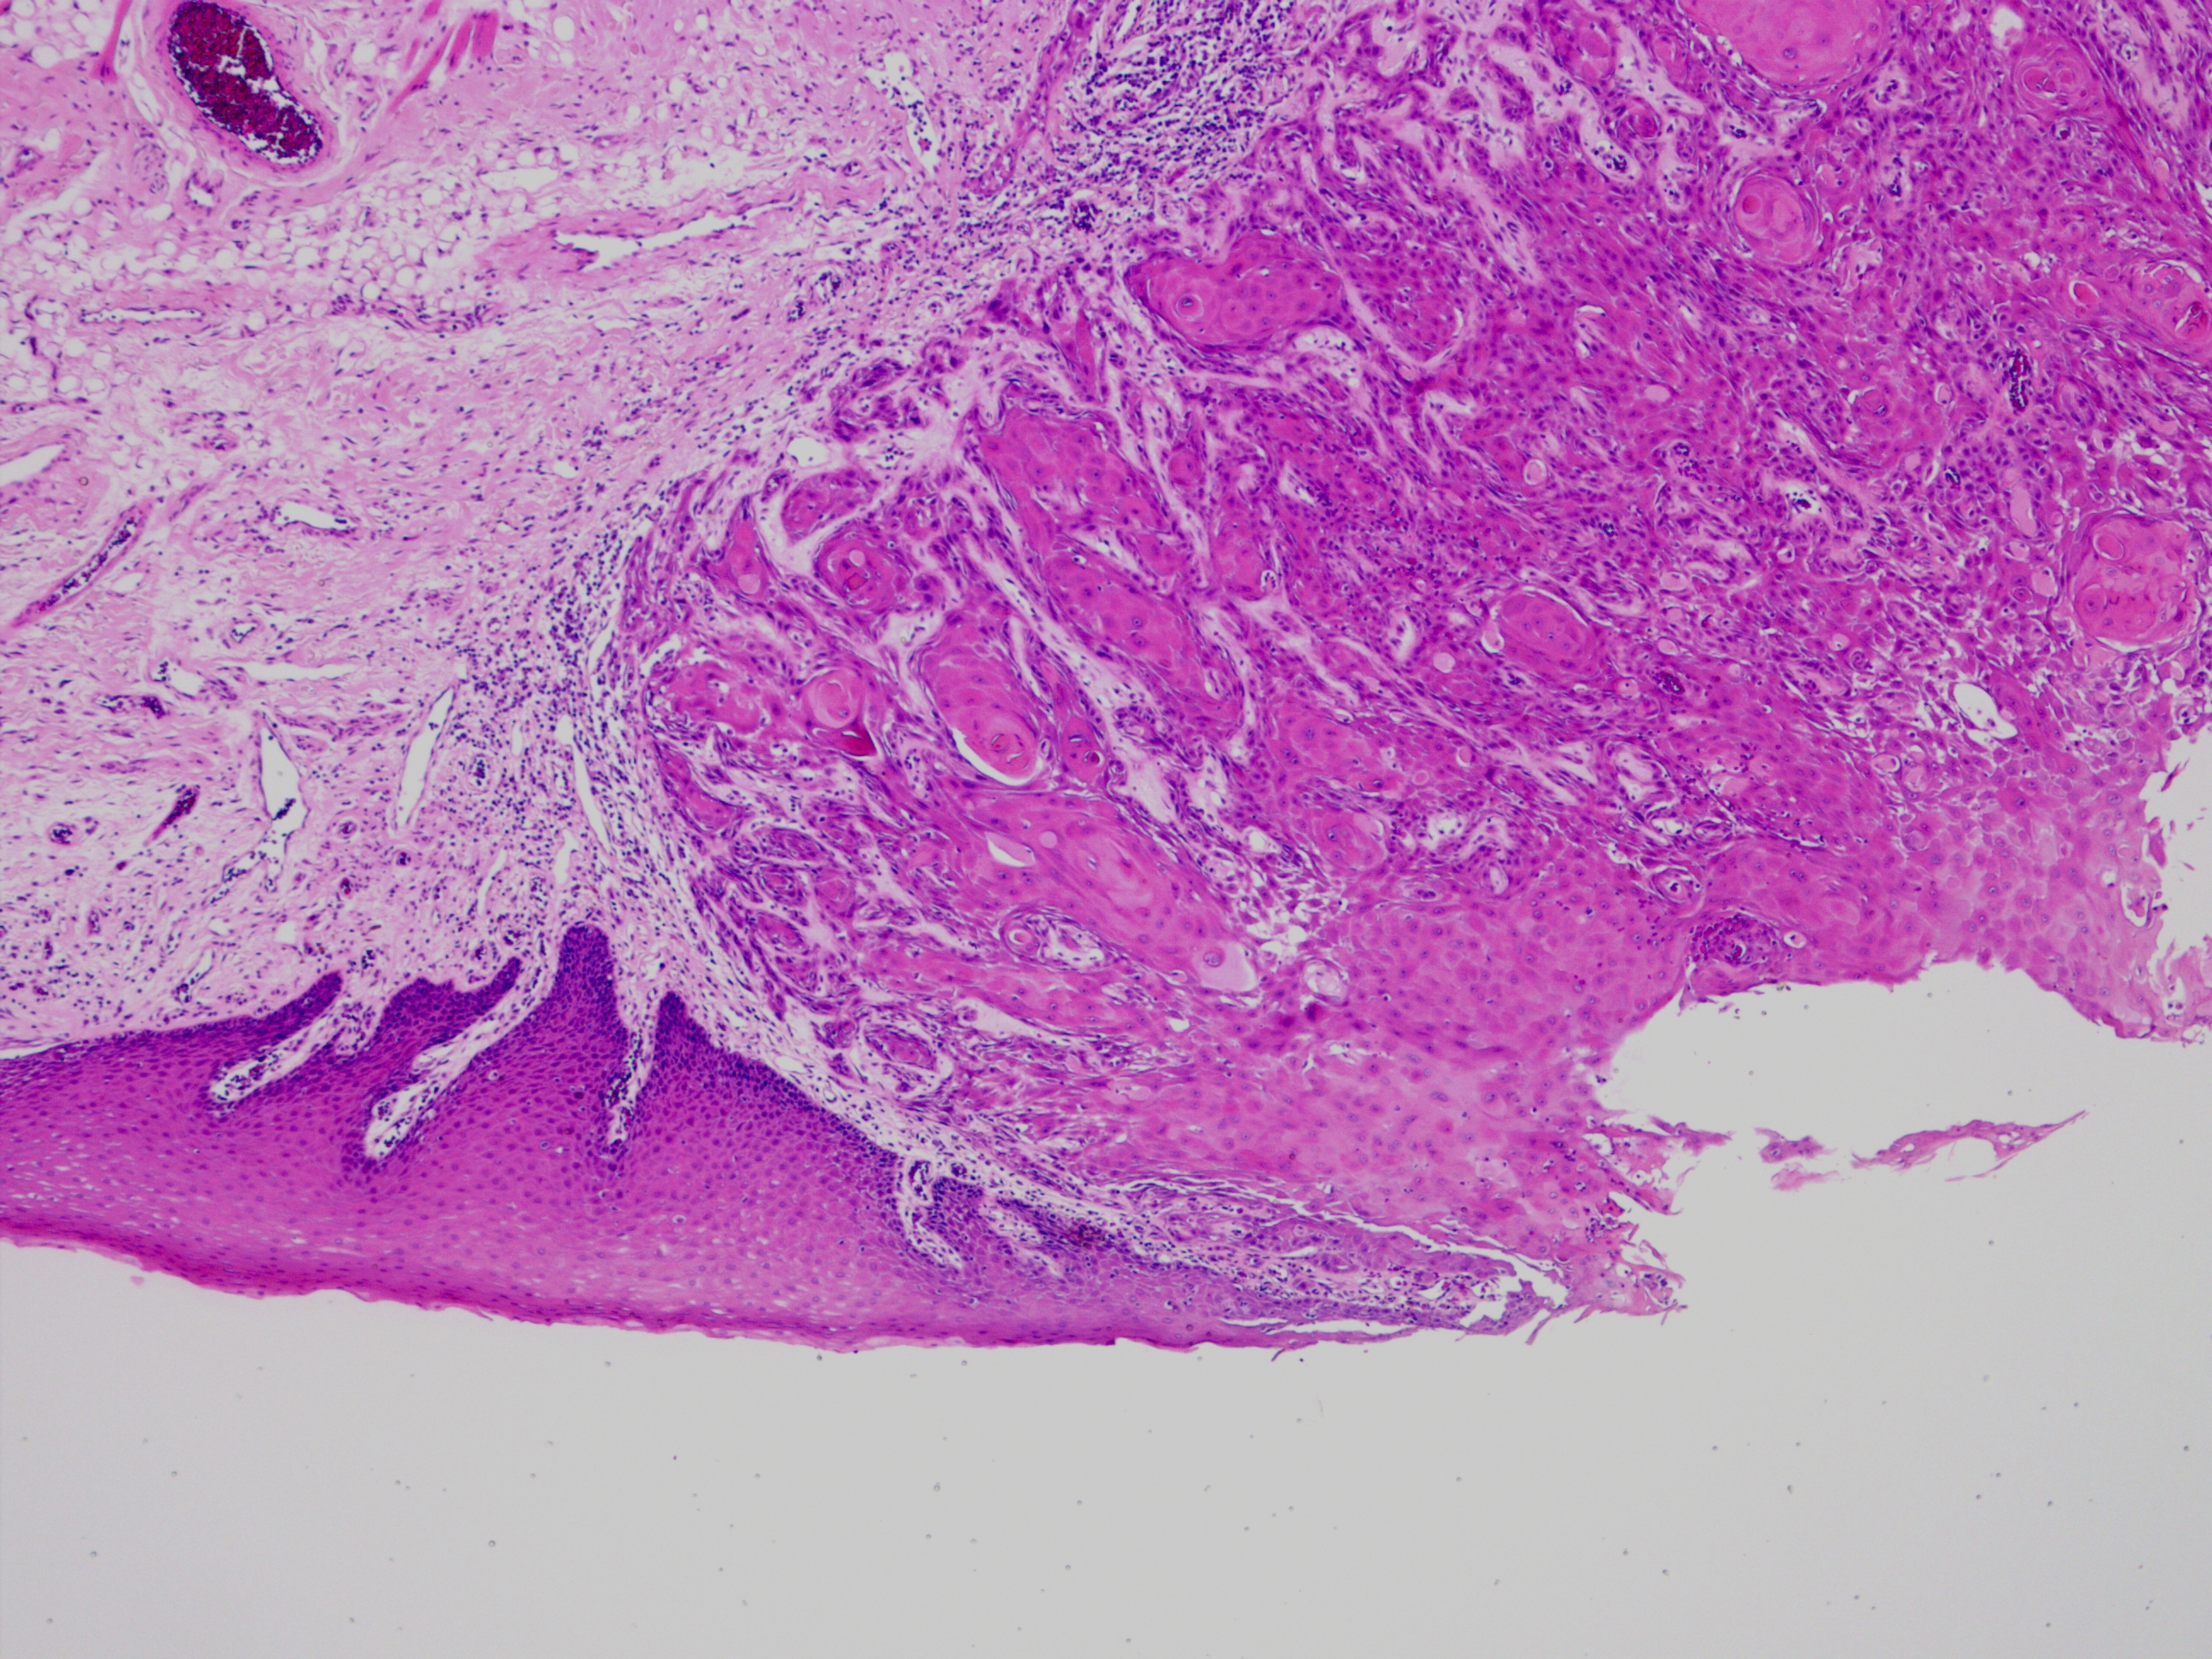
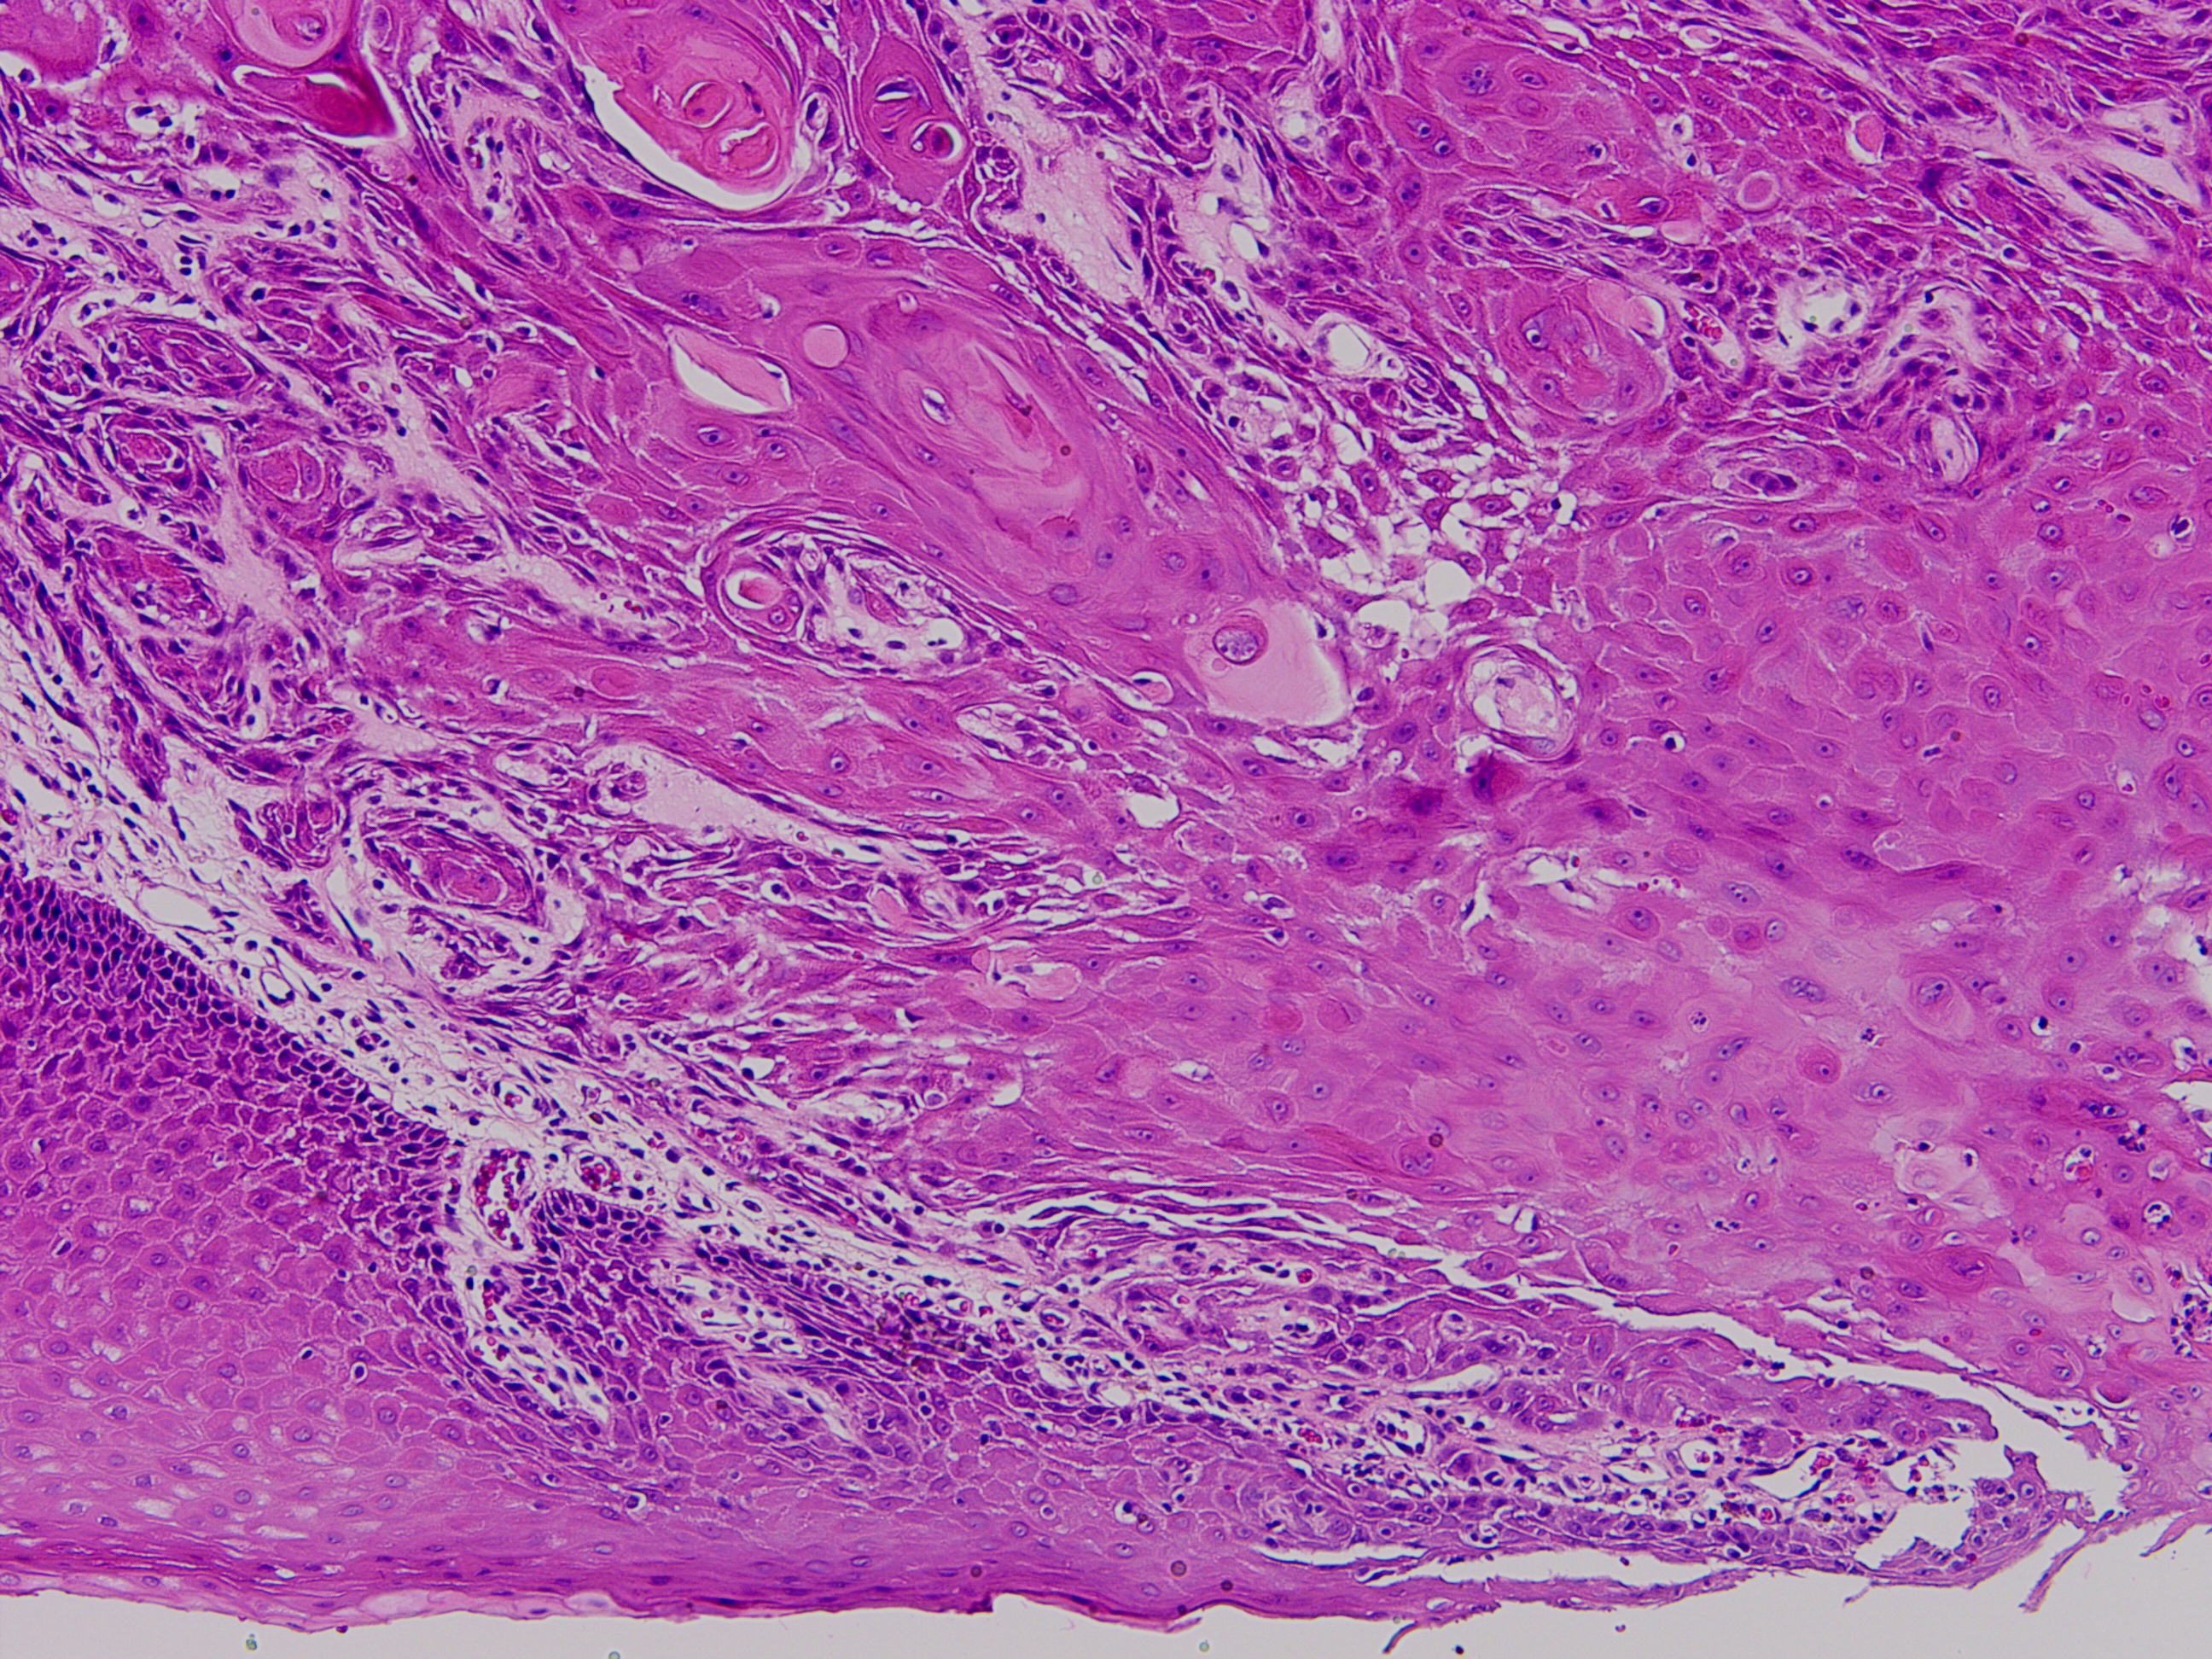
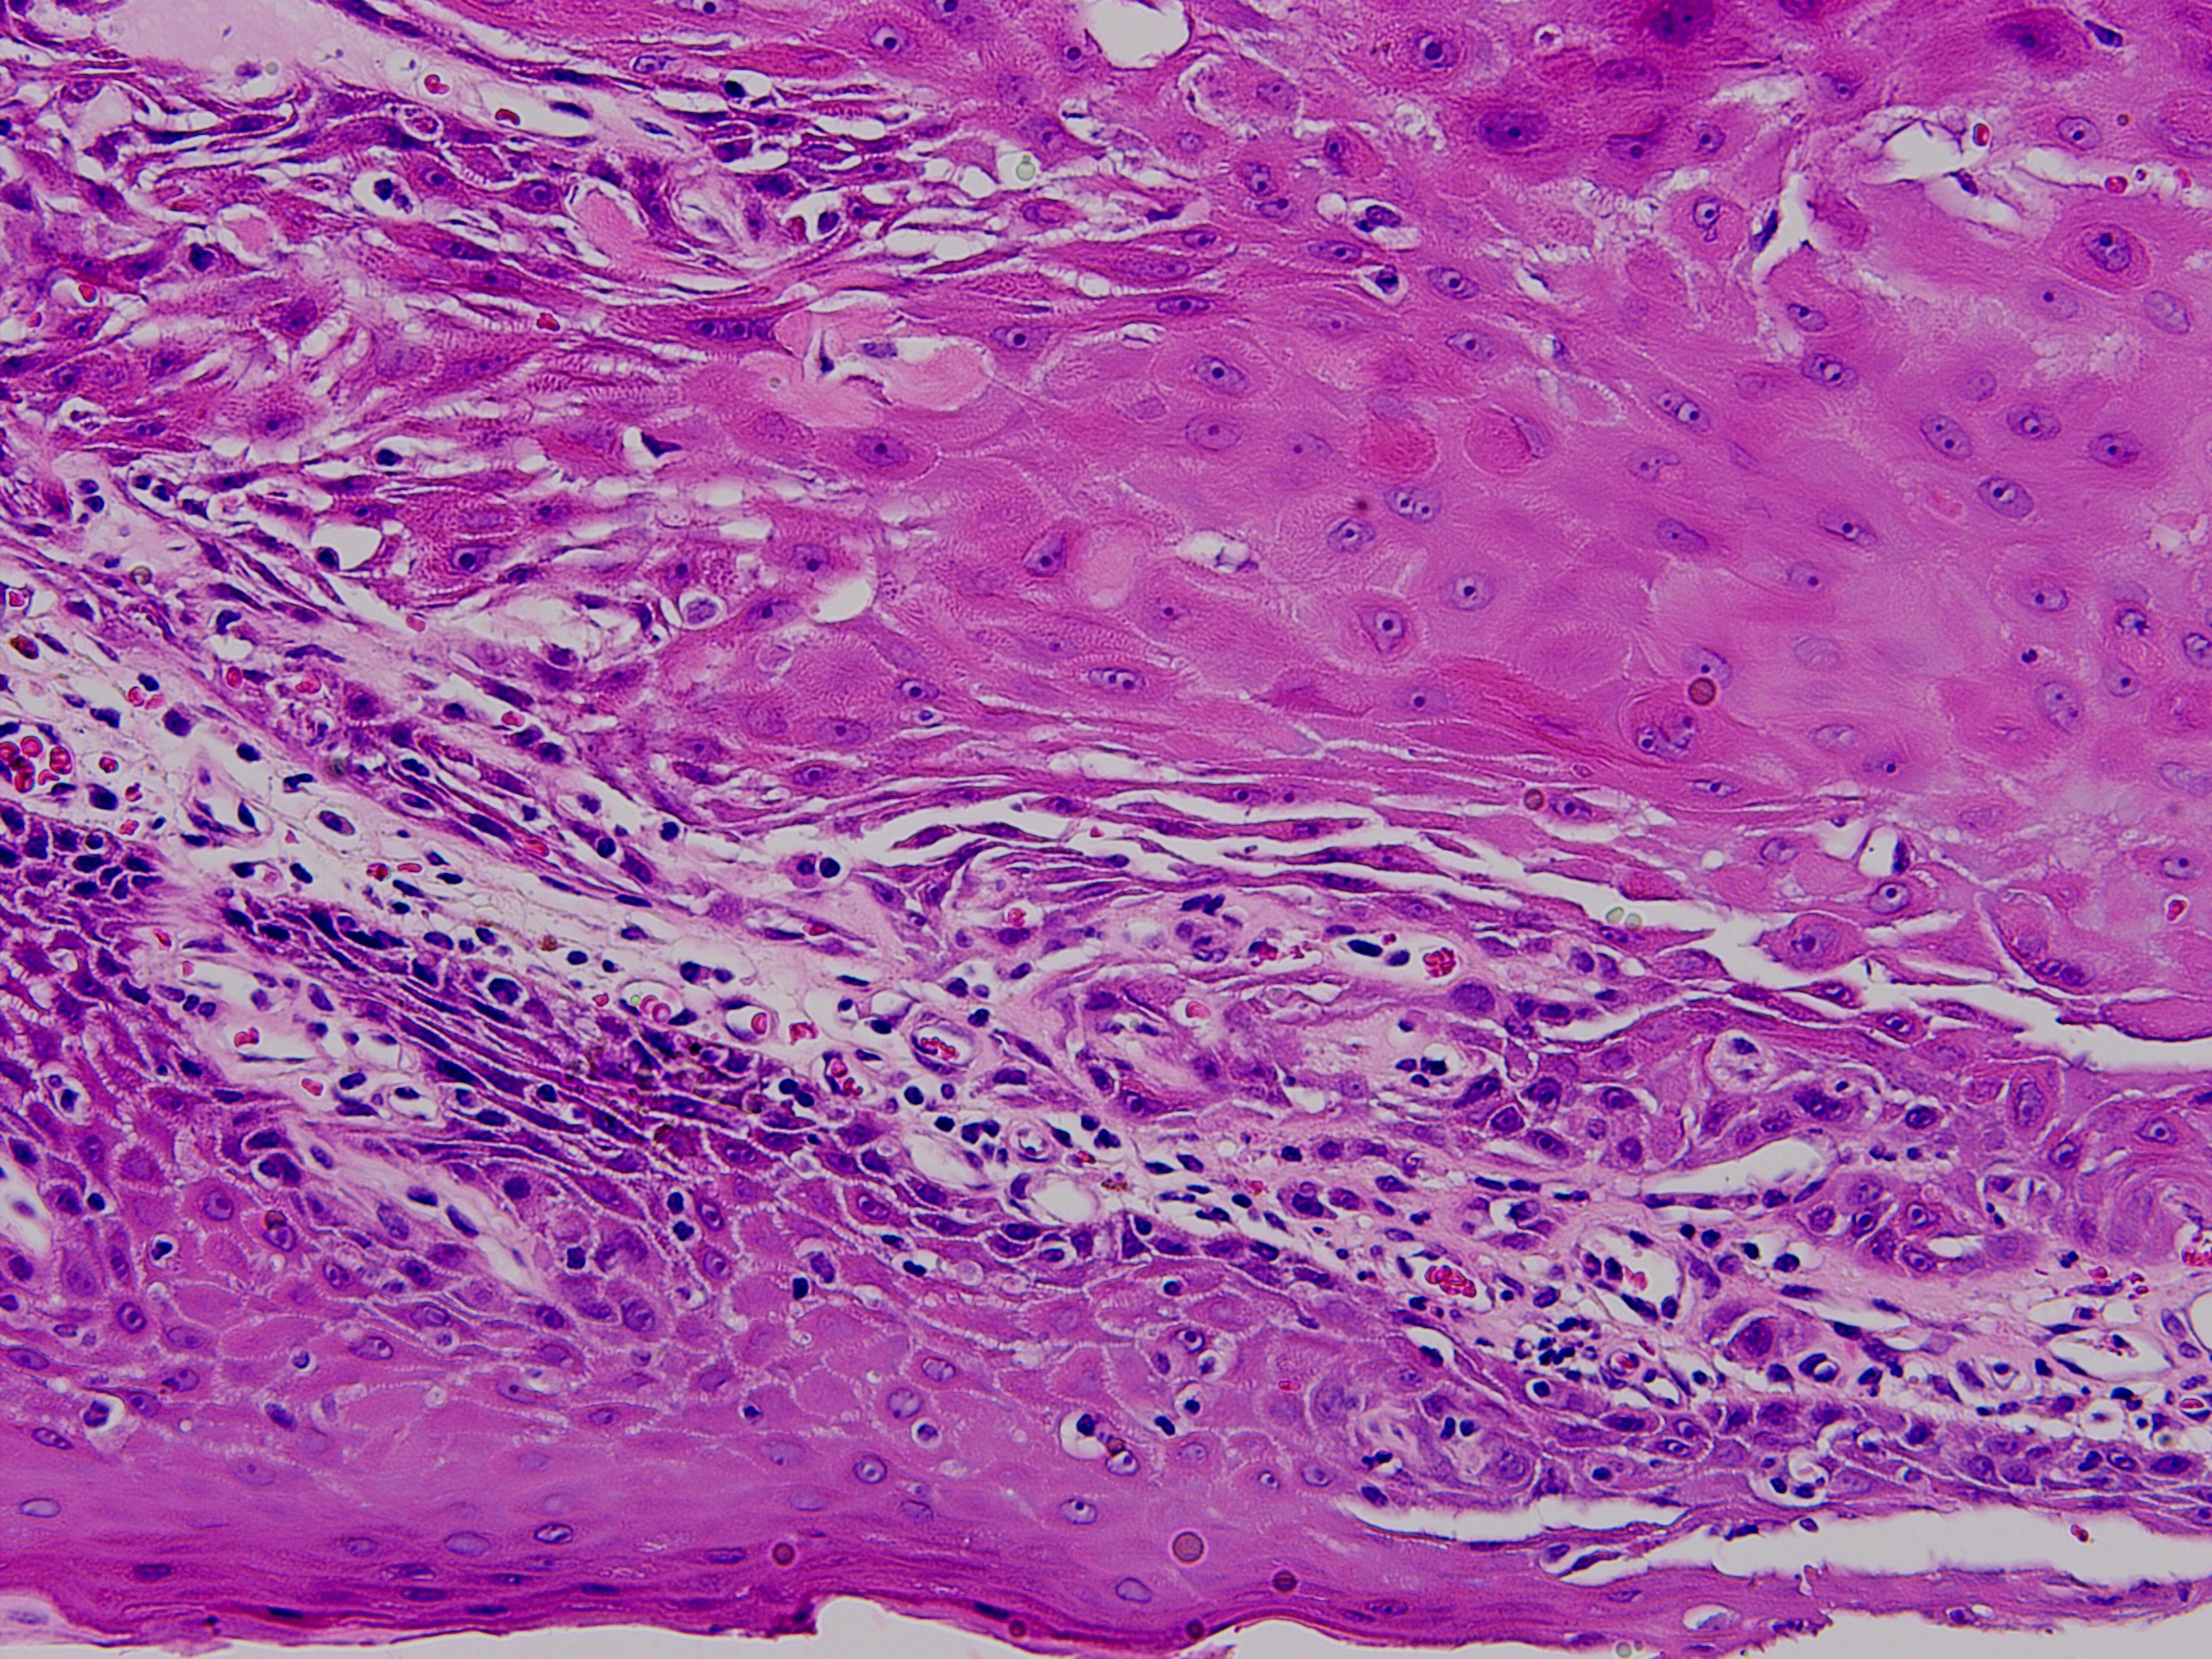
Three views of one area at original magnifications of x40, x100 and x200, in that order: a lesion removed from the tongue, stained with H&E, showing the tumor.
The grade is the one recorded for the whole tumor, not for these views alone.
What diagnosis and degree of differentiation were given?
Moderately differentiated squamous cell carcinoma (G2).